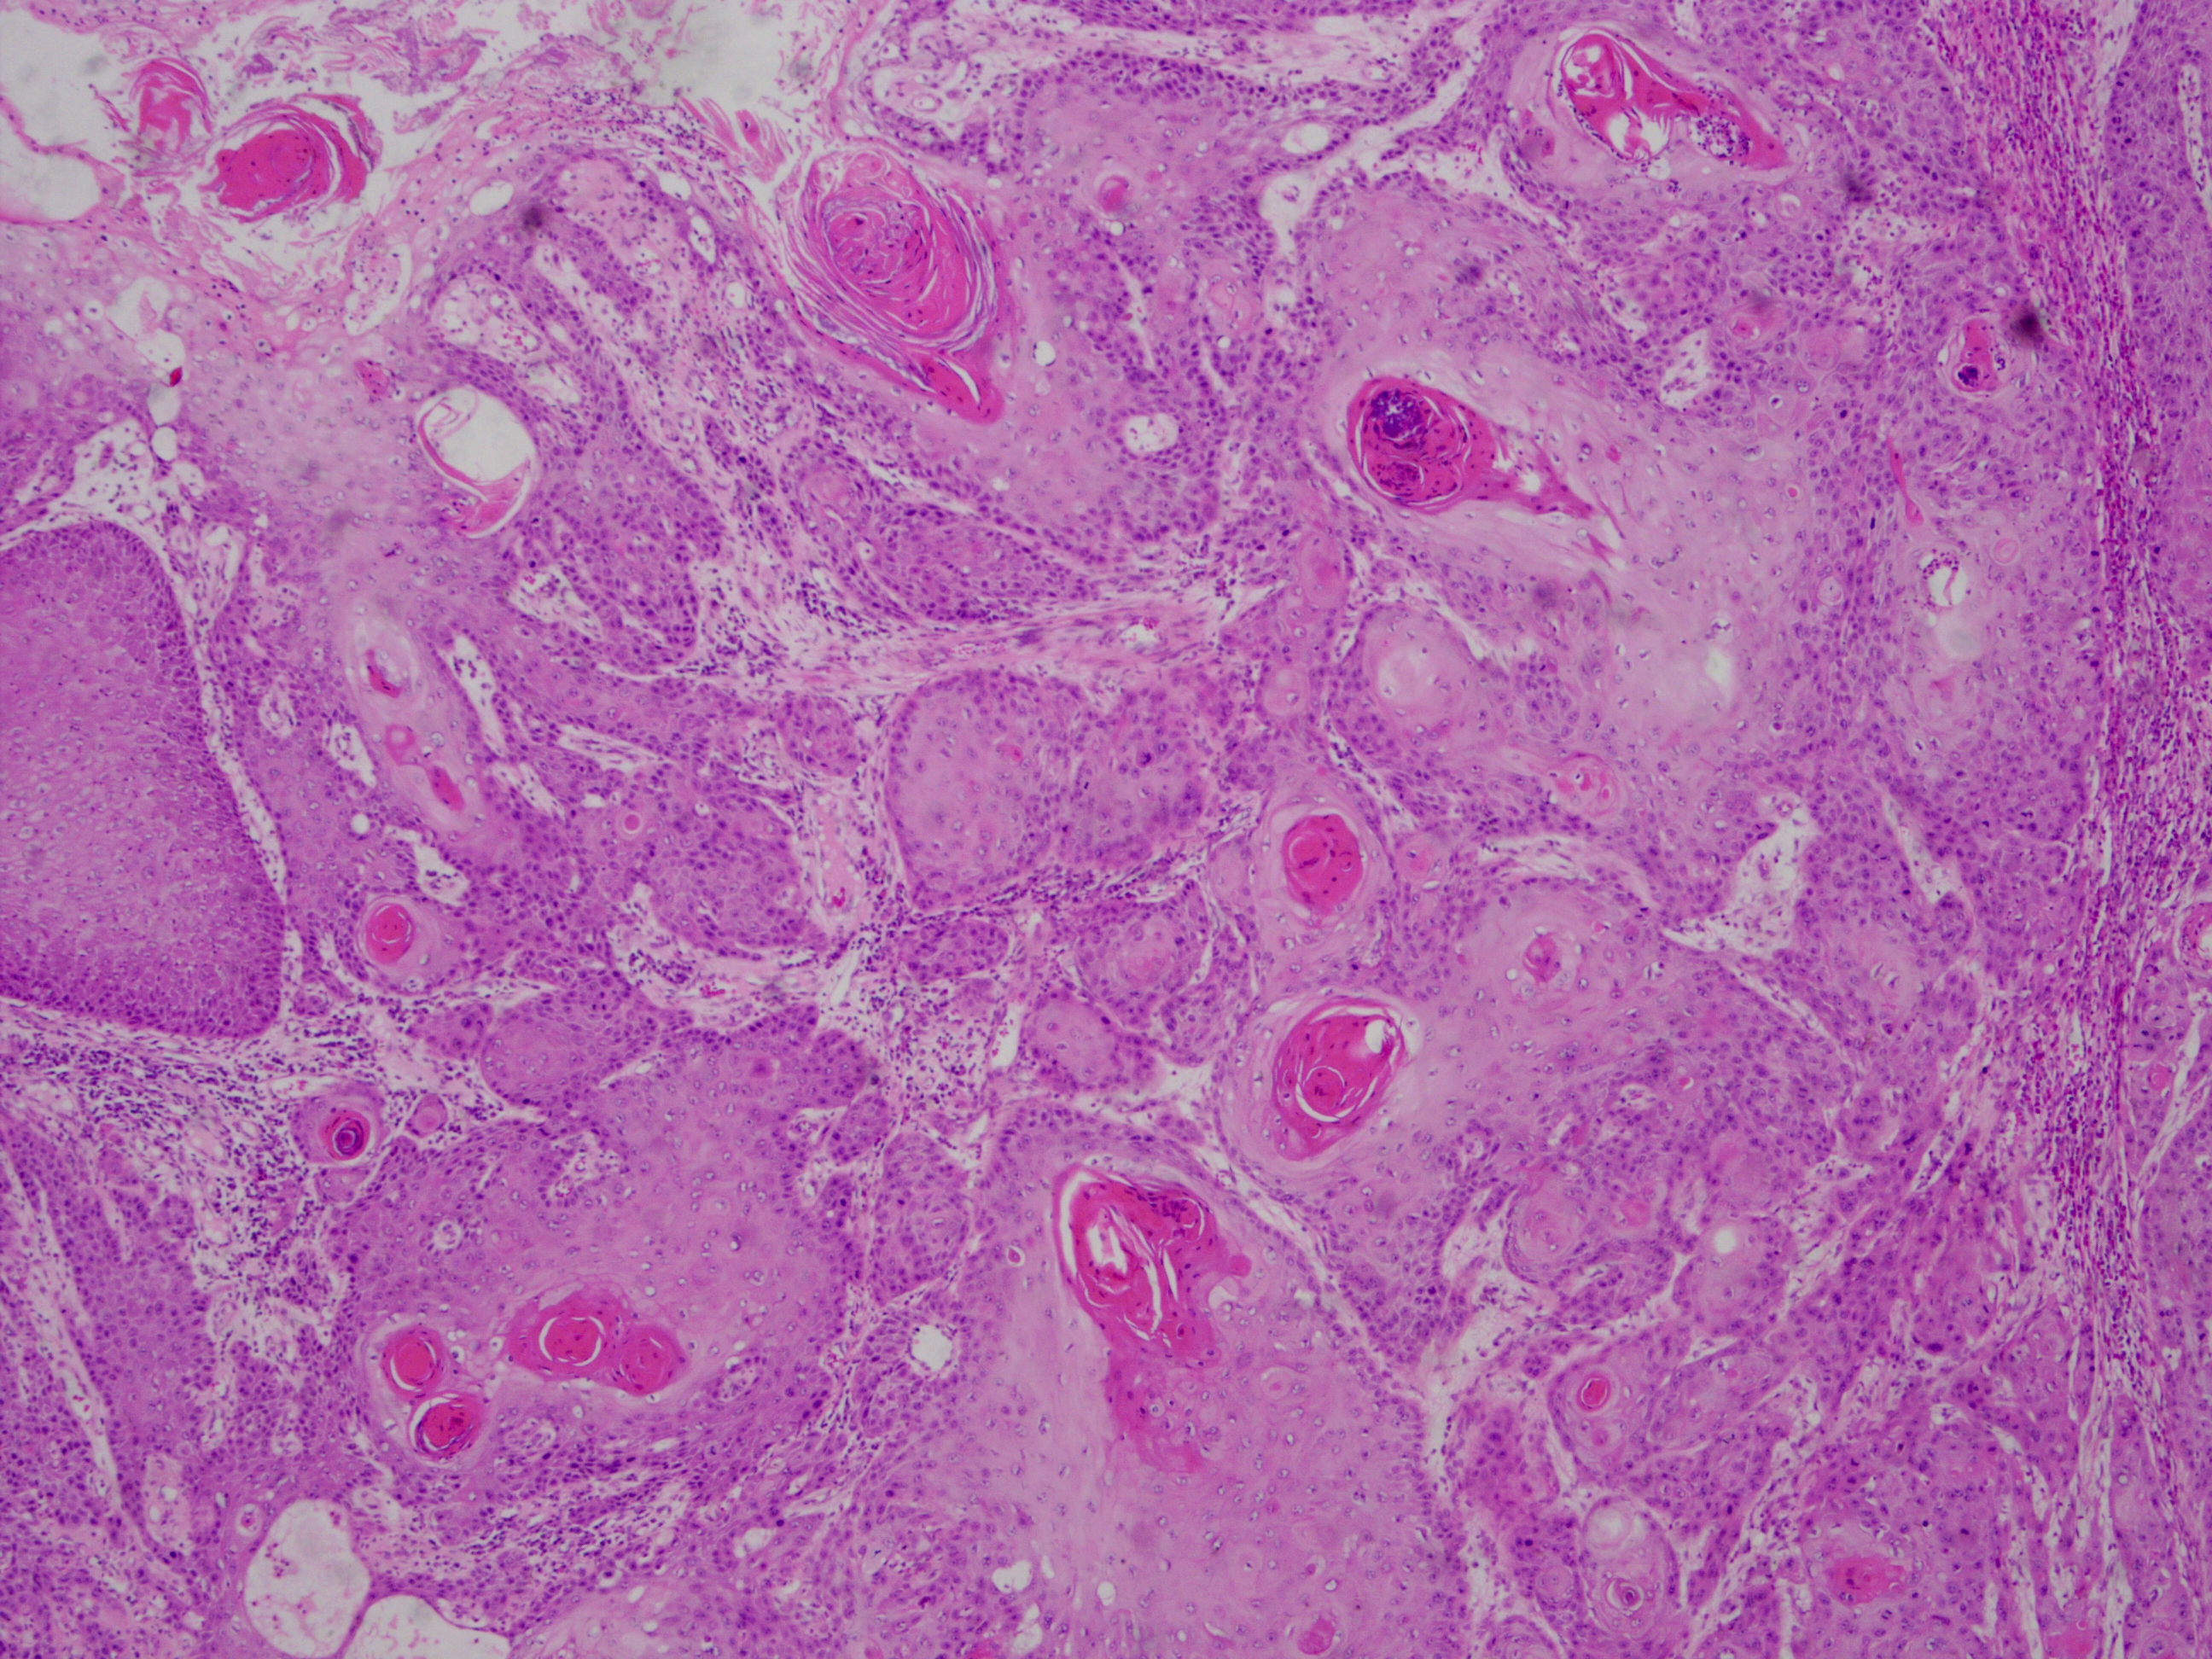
(H&E, 4× objective)
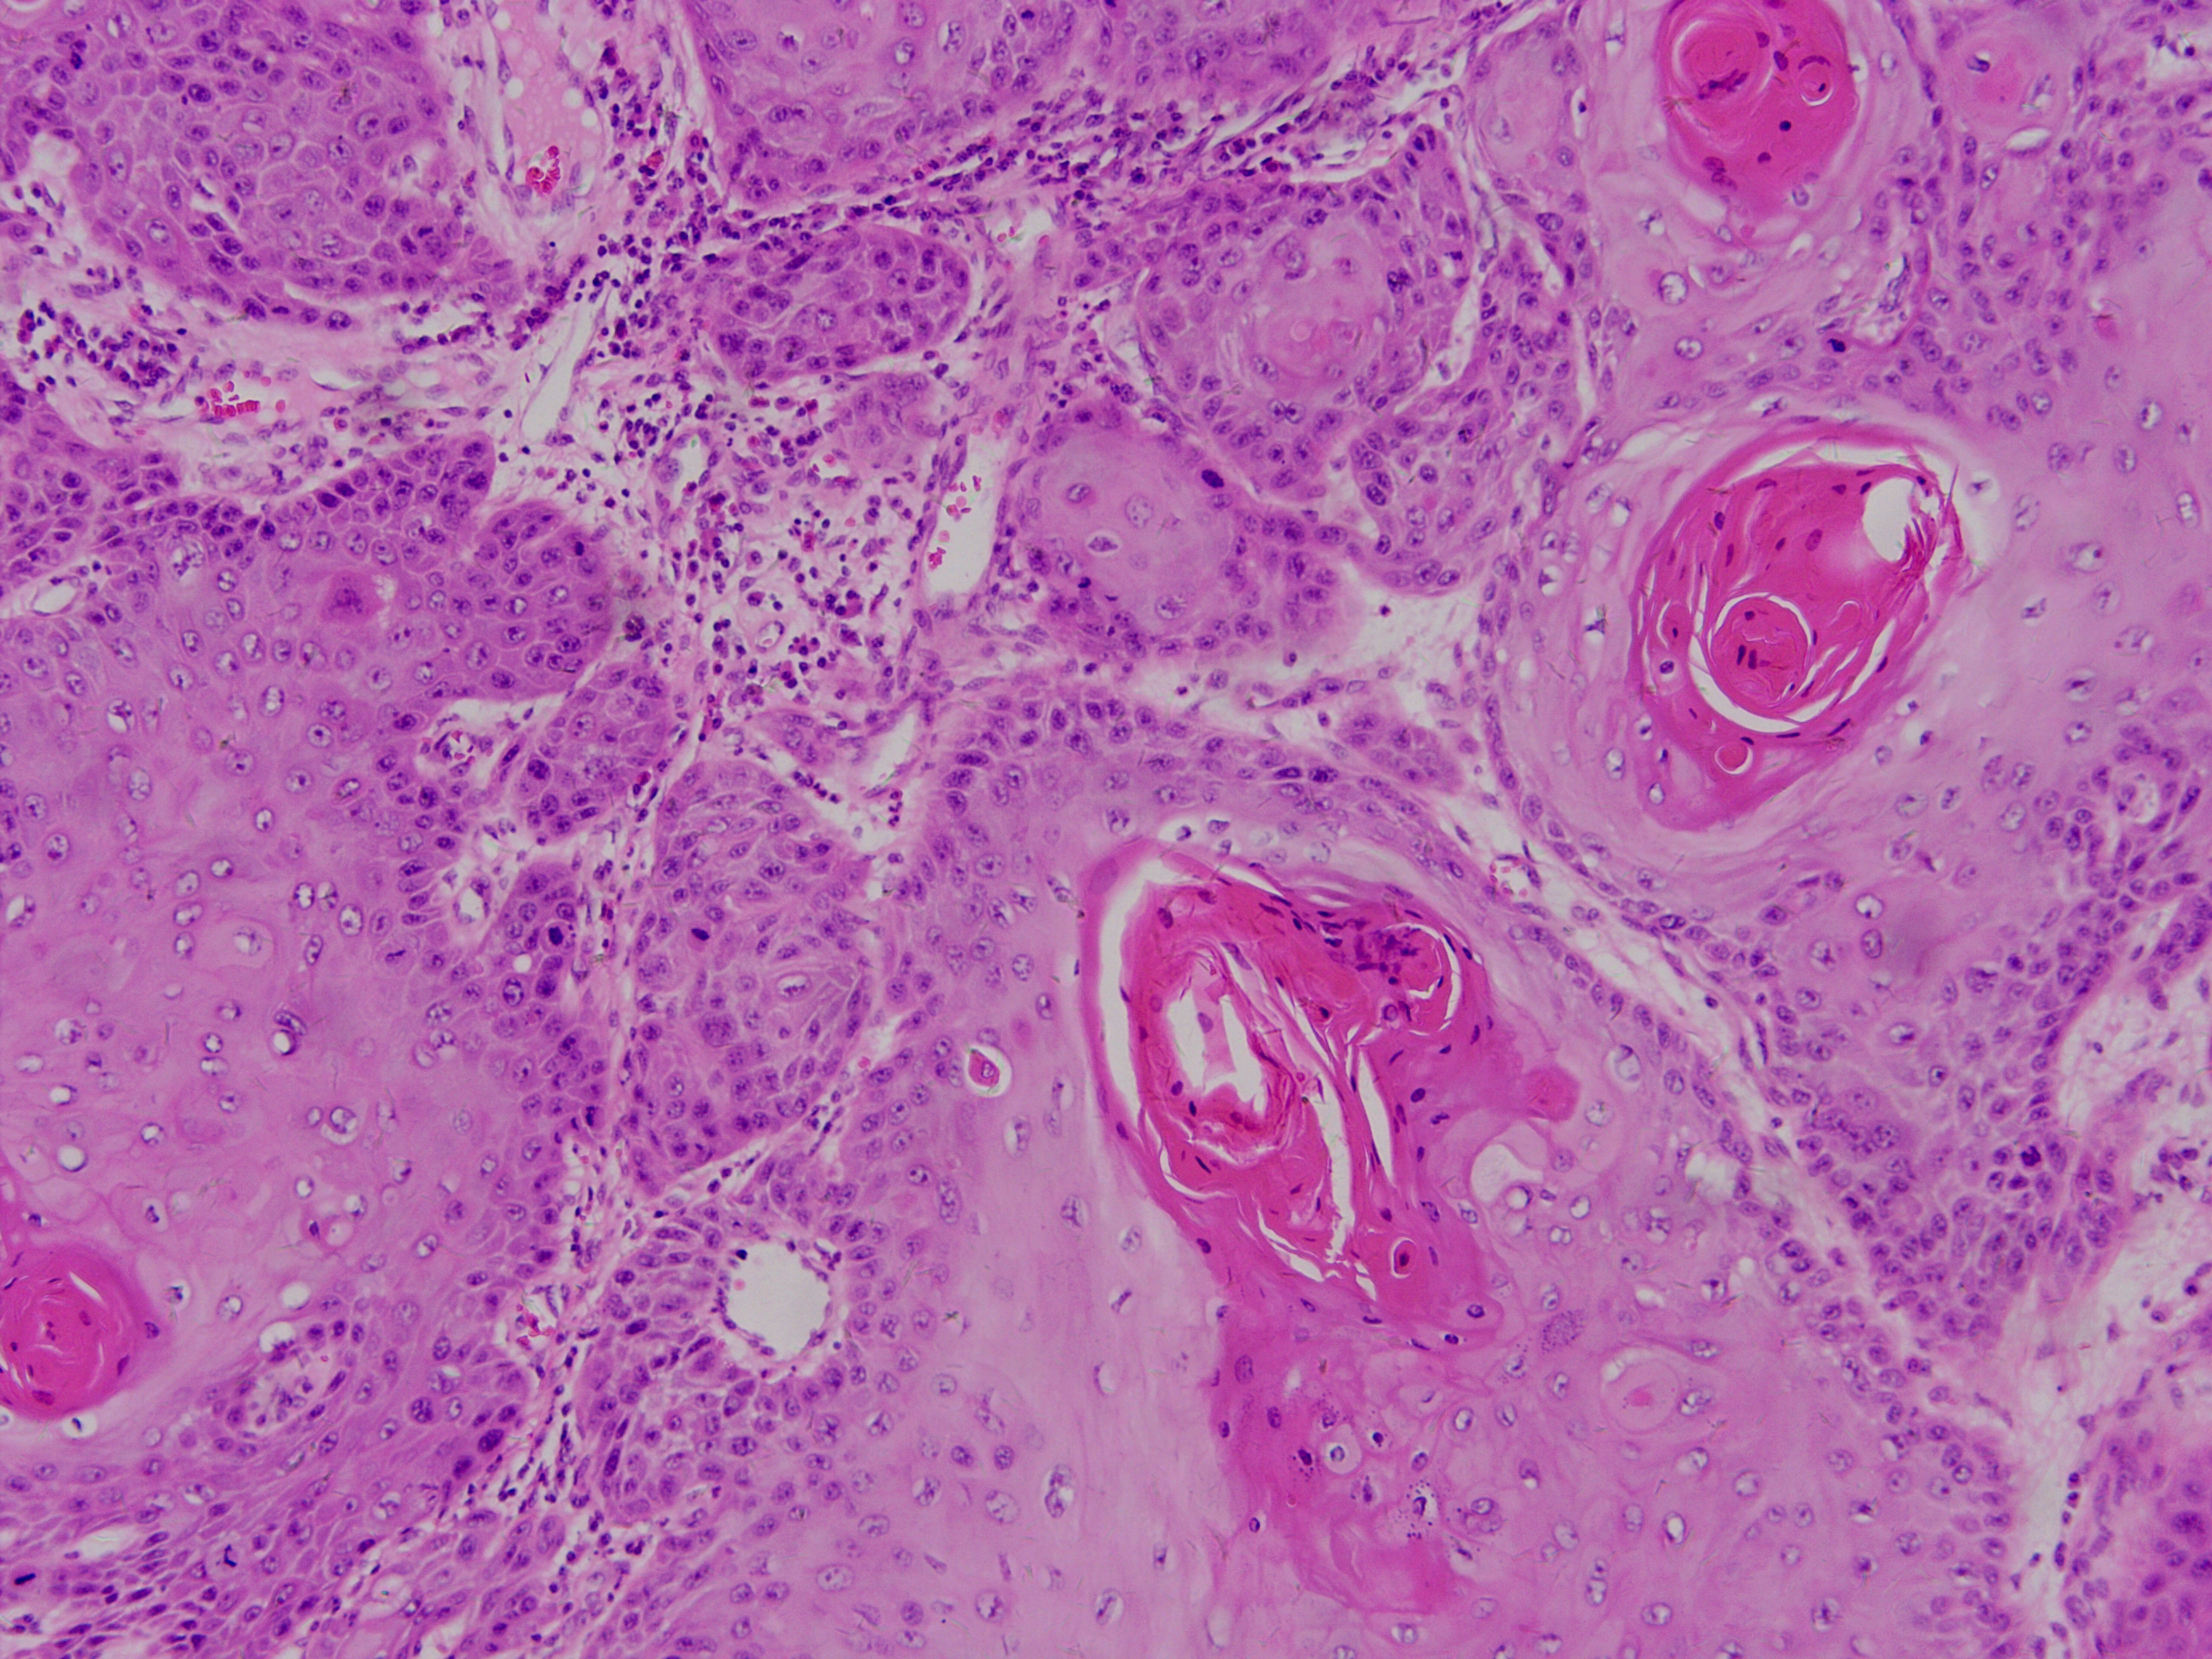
(H&E, 10× objective)
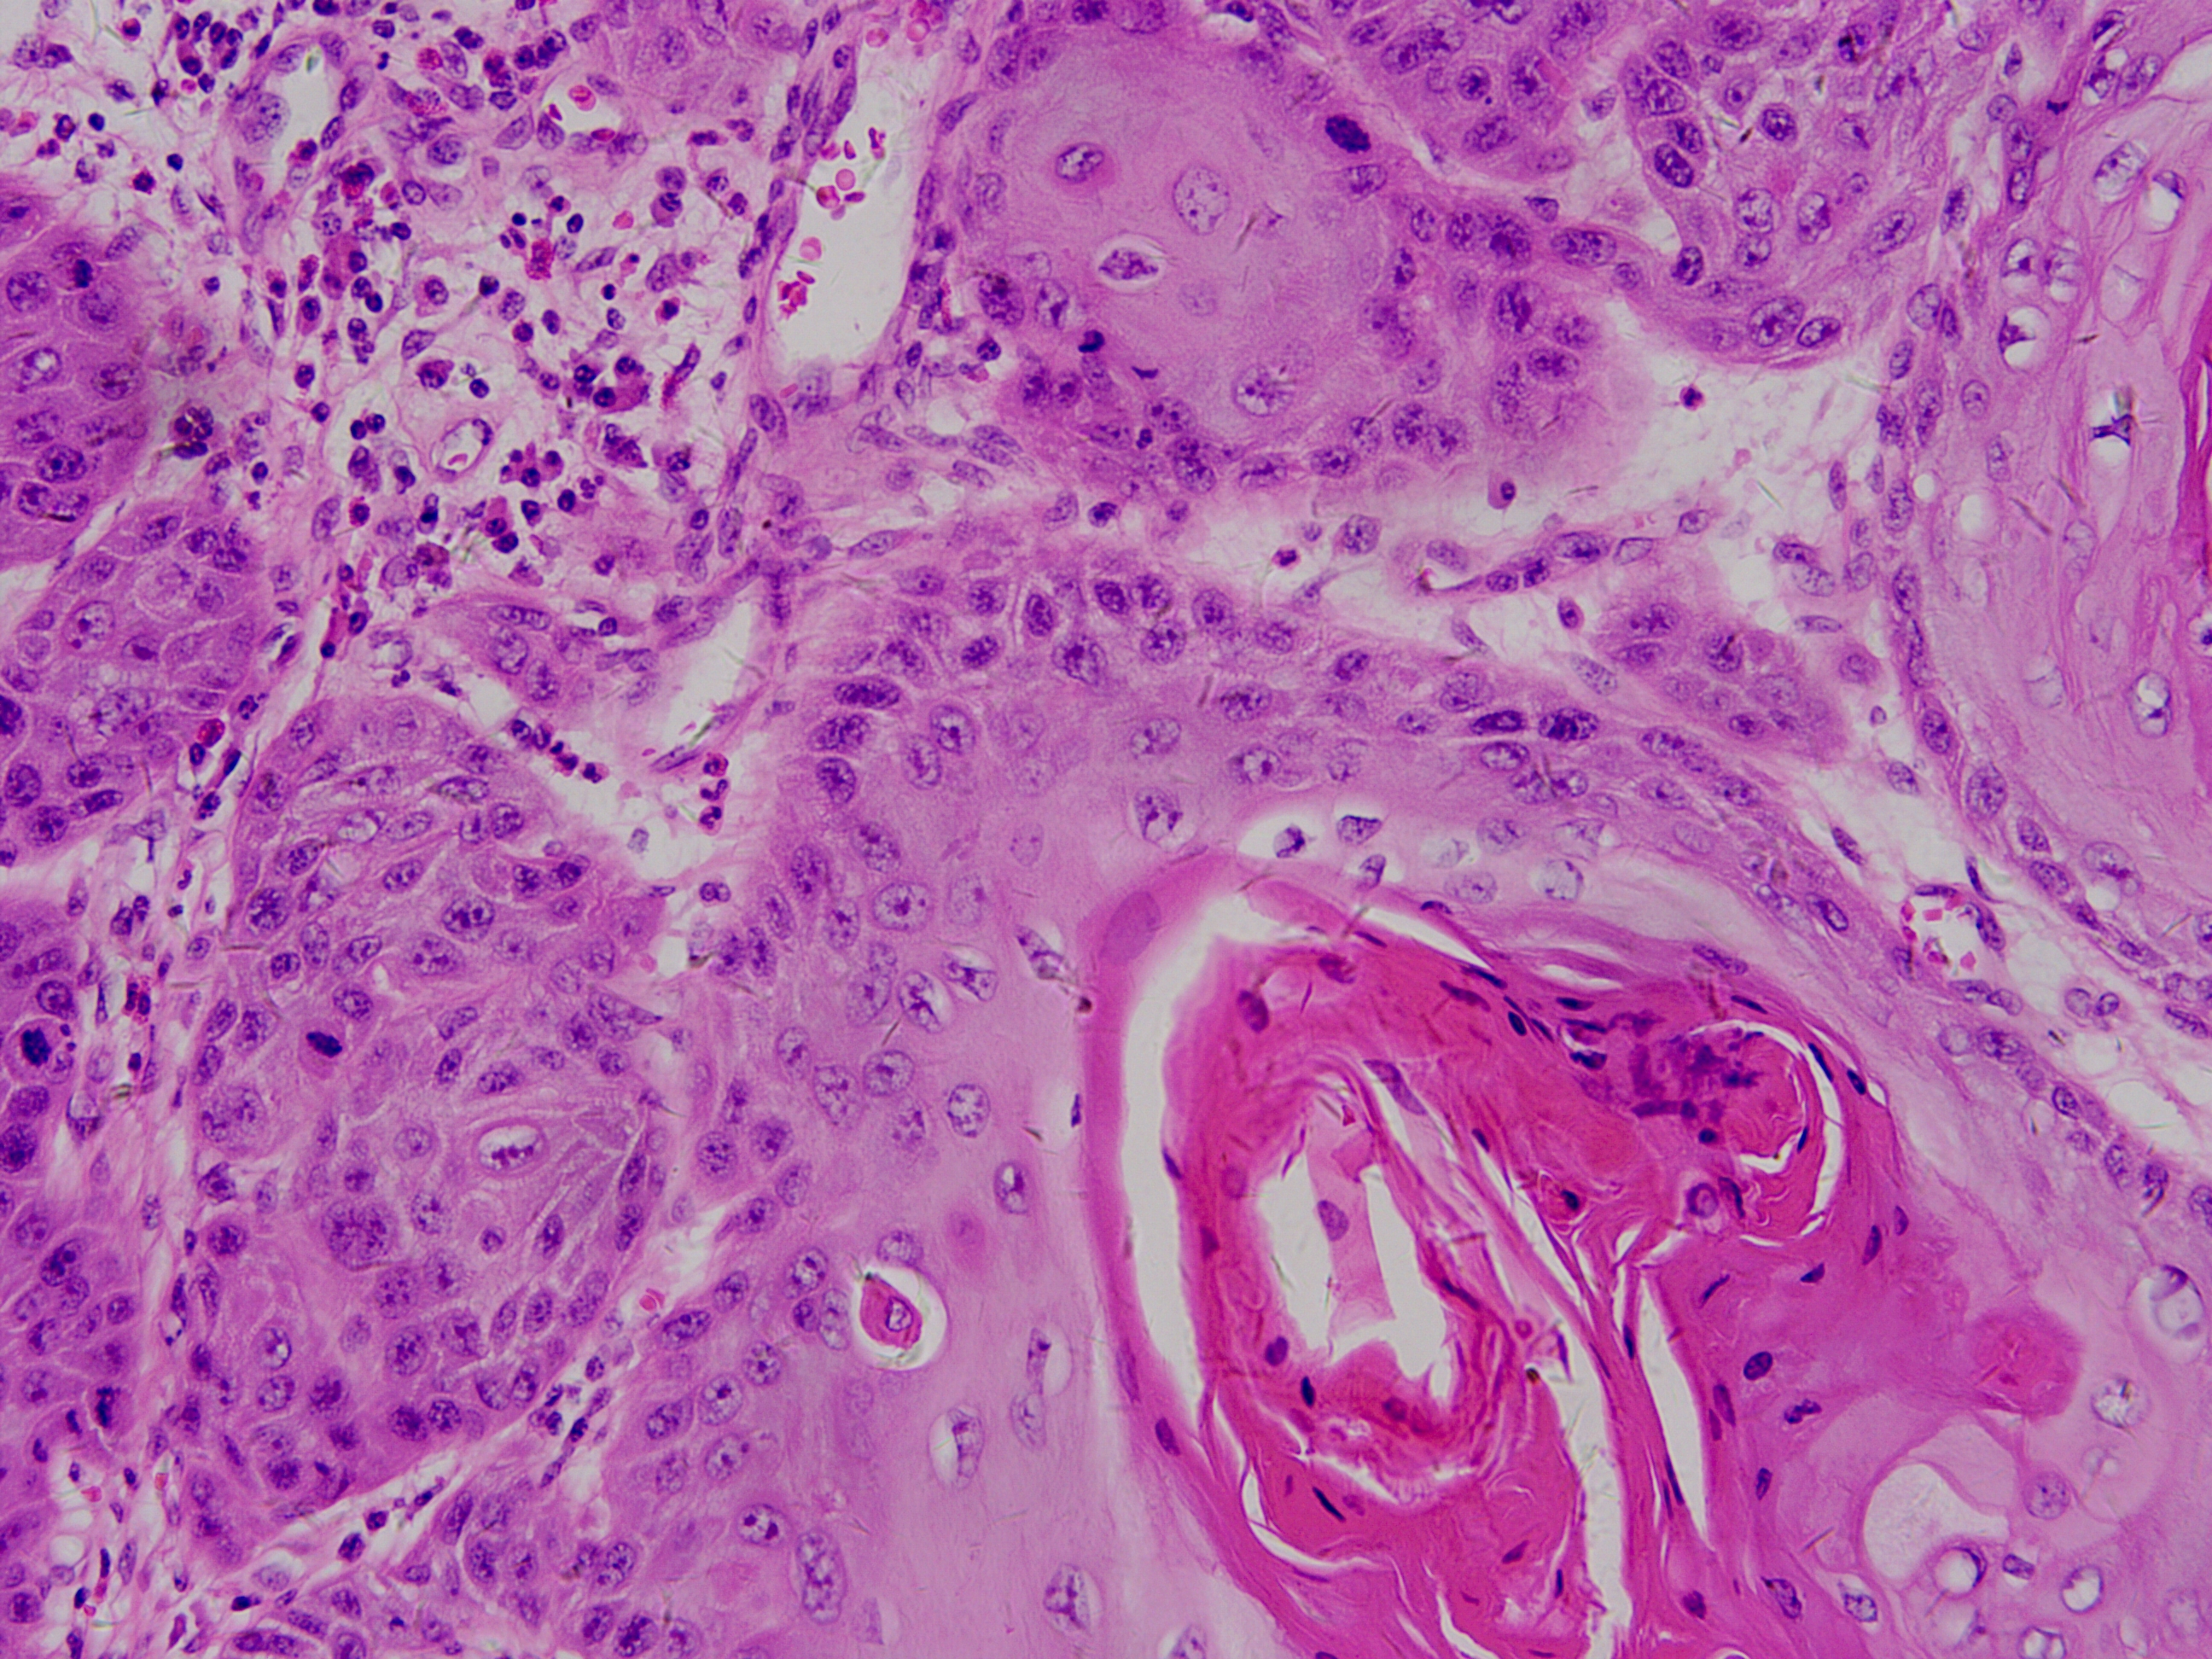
(H&E, 20× objective)
Light microscopy, hematoxylin and eosin stain, tissue from the gingiva or jaw. In view is the core of the tumor.
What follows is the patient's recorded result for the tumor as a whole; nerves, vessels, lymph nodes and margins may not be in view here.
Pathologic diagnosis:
Well differentiated squamous cell carcinoma (G1).
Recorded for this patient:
The record does not list perineural invasion (PNI), vascular invasion or metastasis to head and neck lymph nodes. The record gives the surgical margin as clear of tumor.